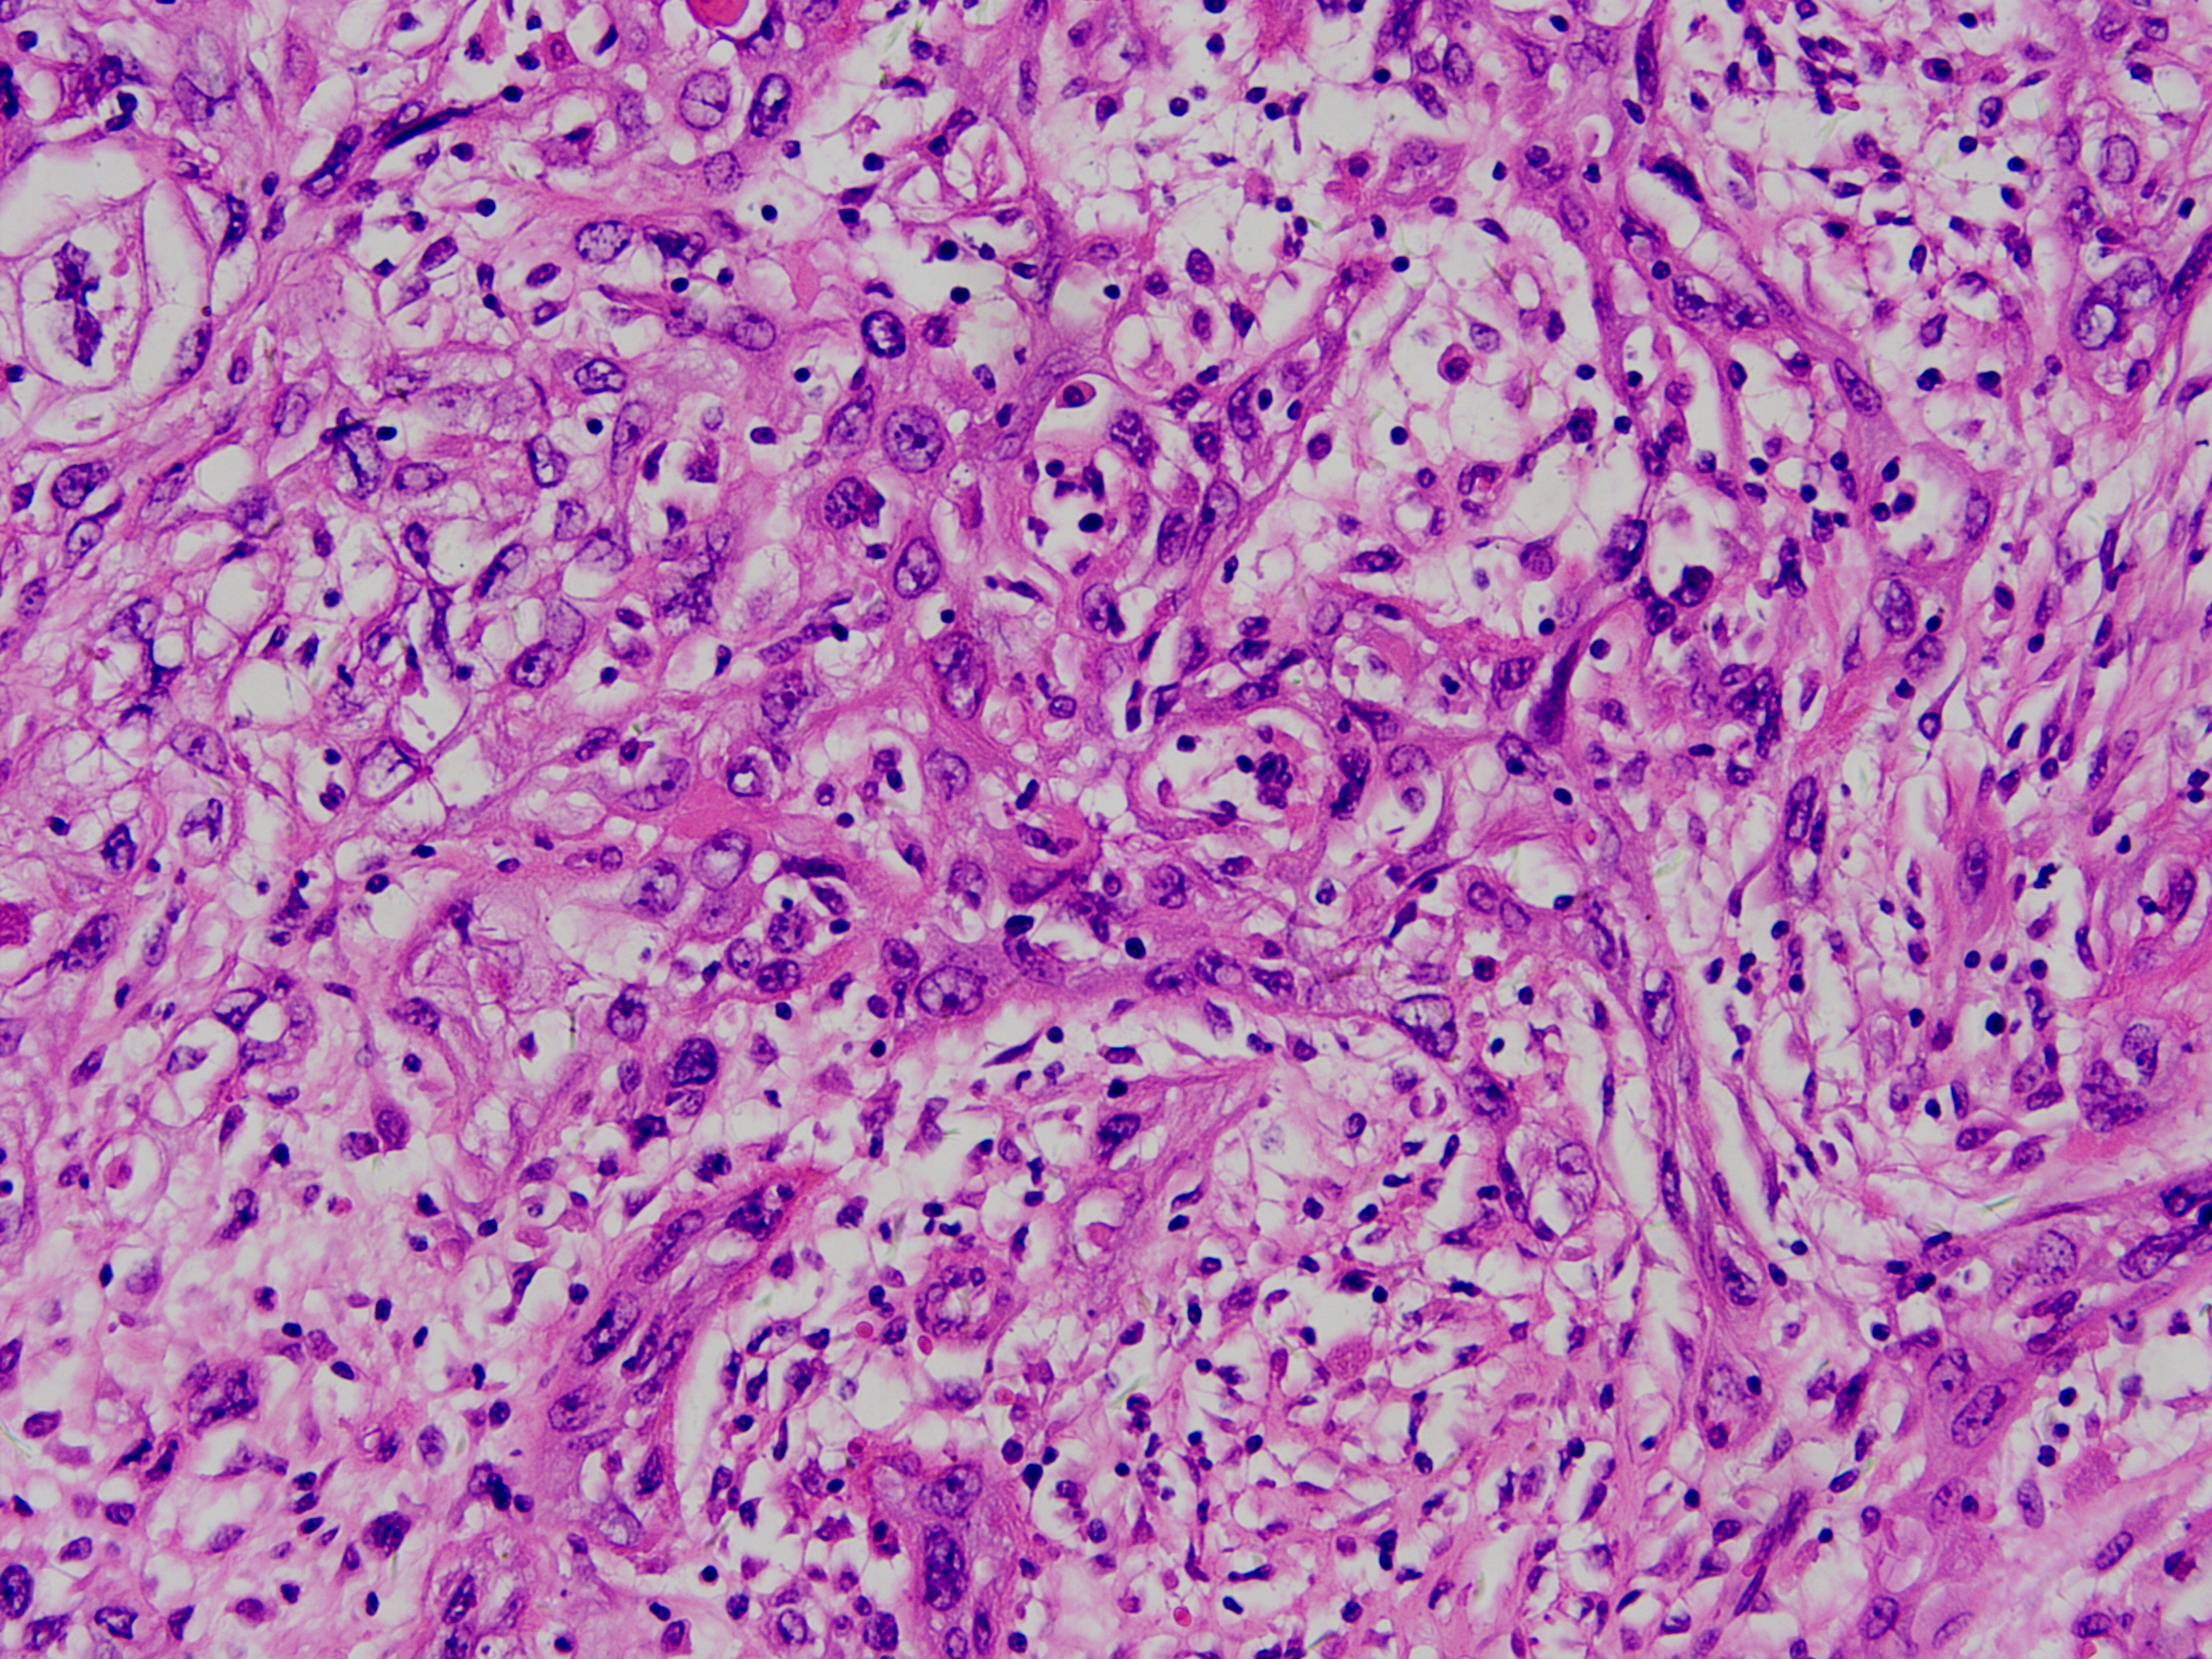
Above: 20x objective.
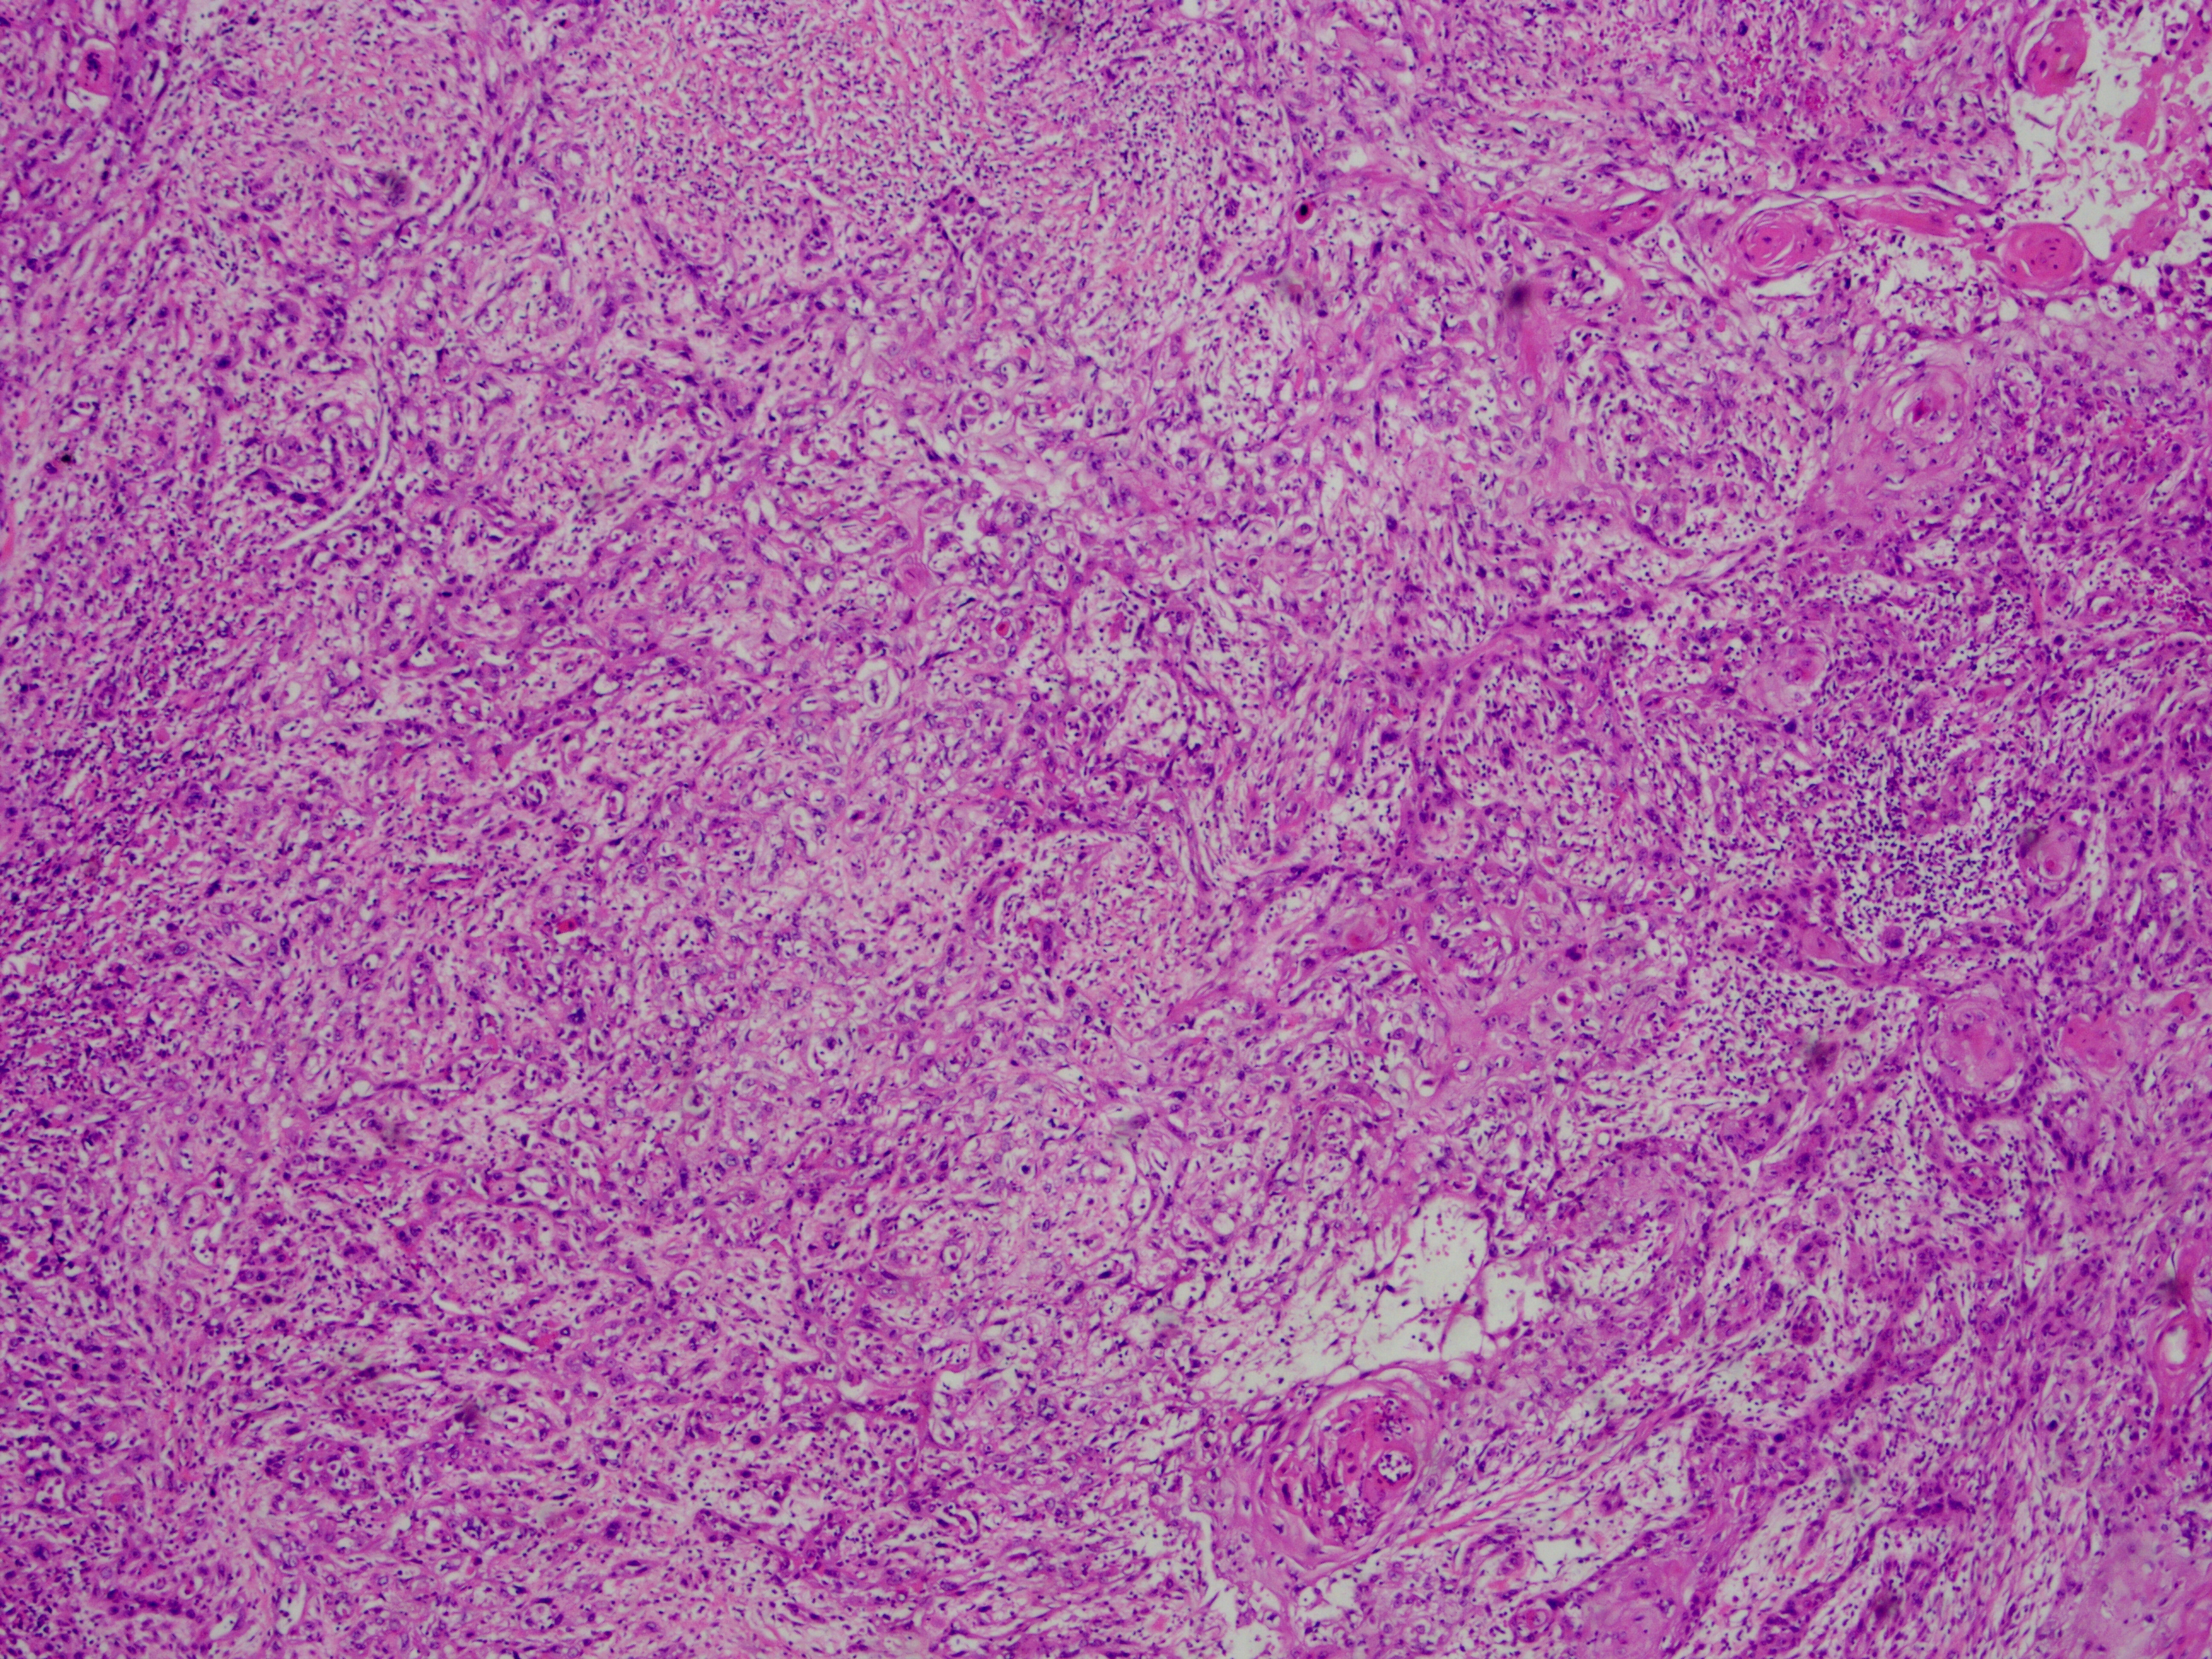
Above: 4x objective.
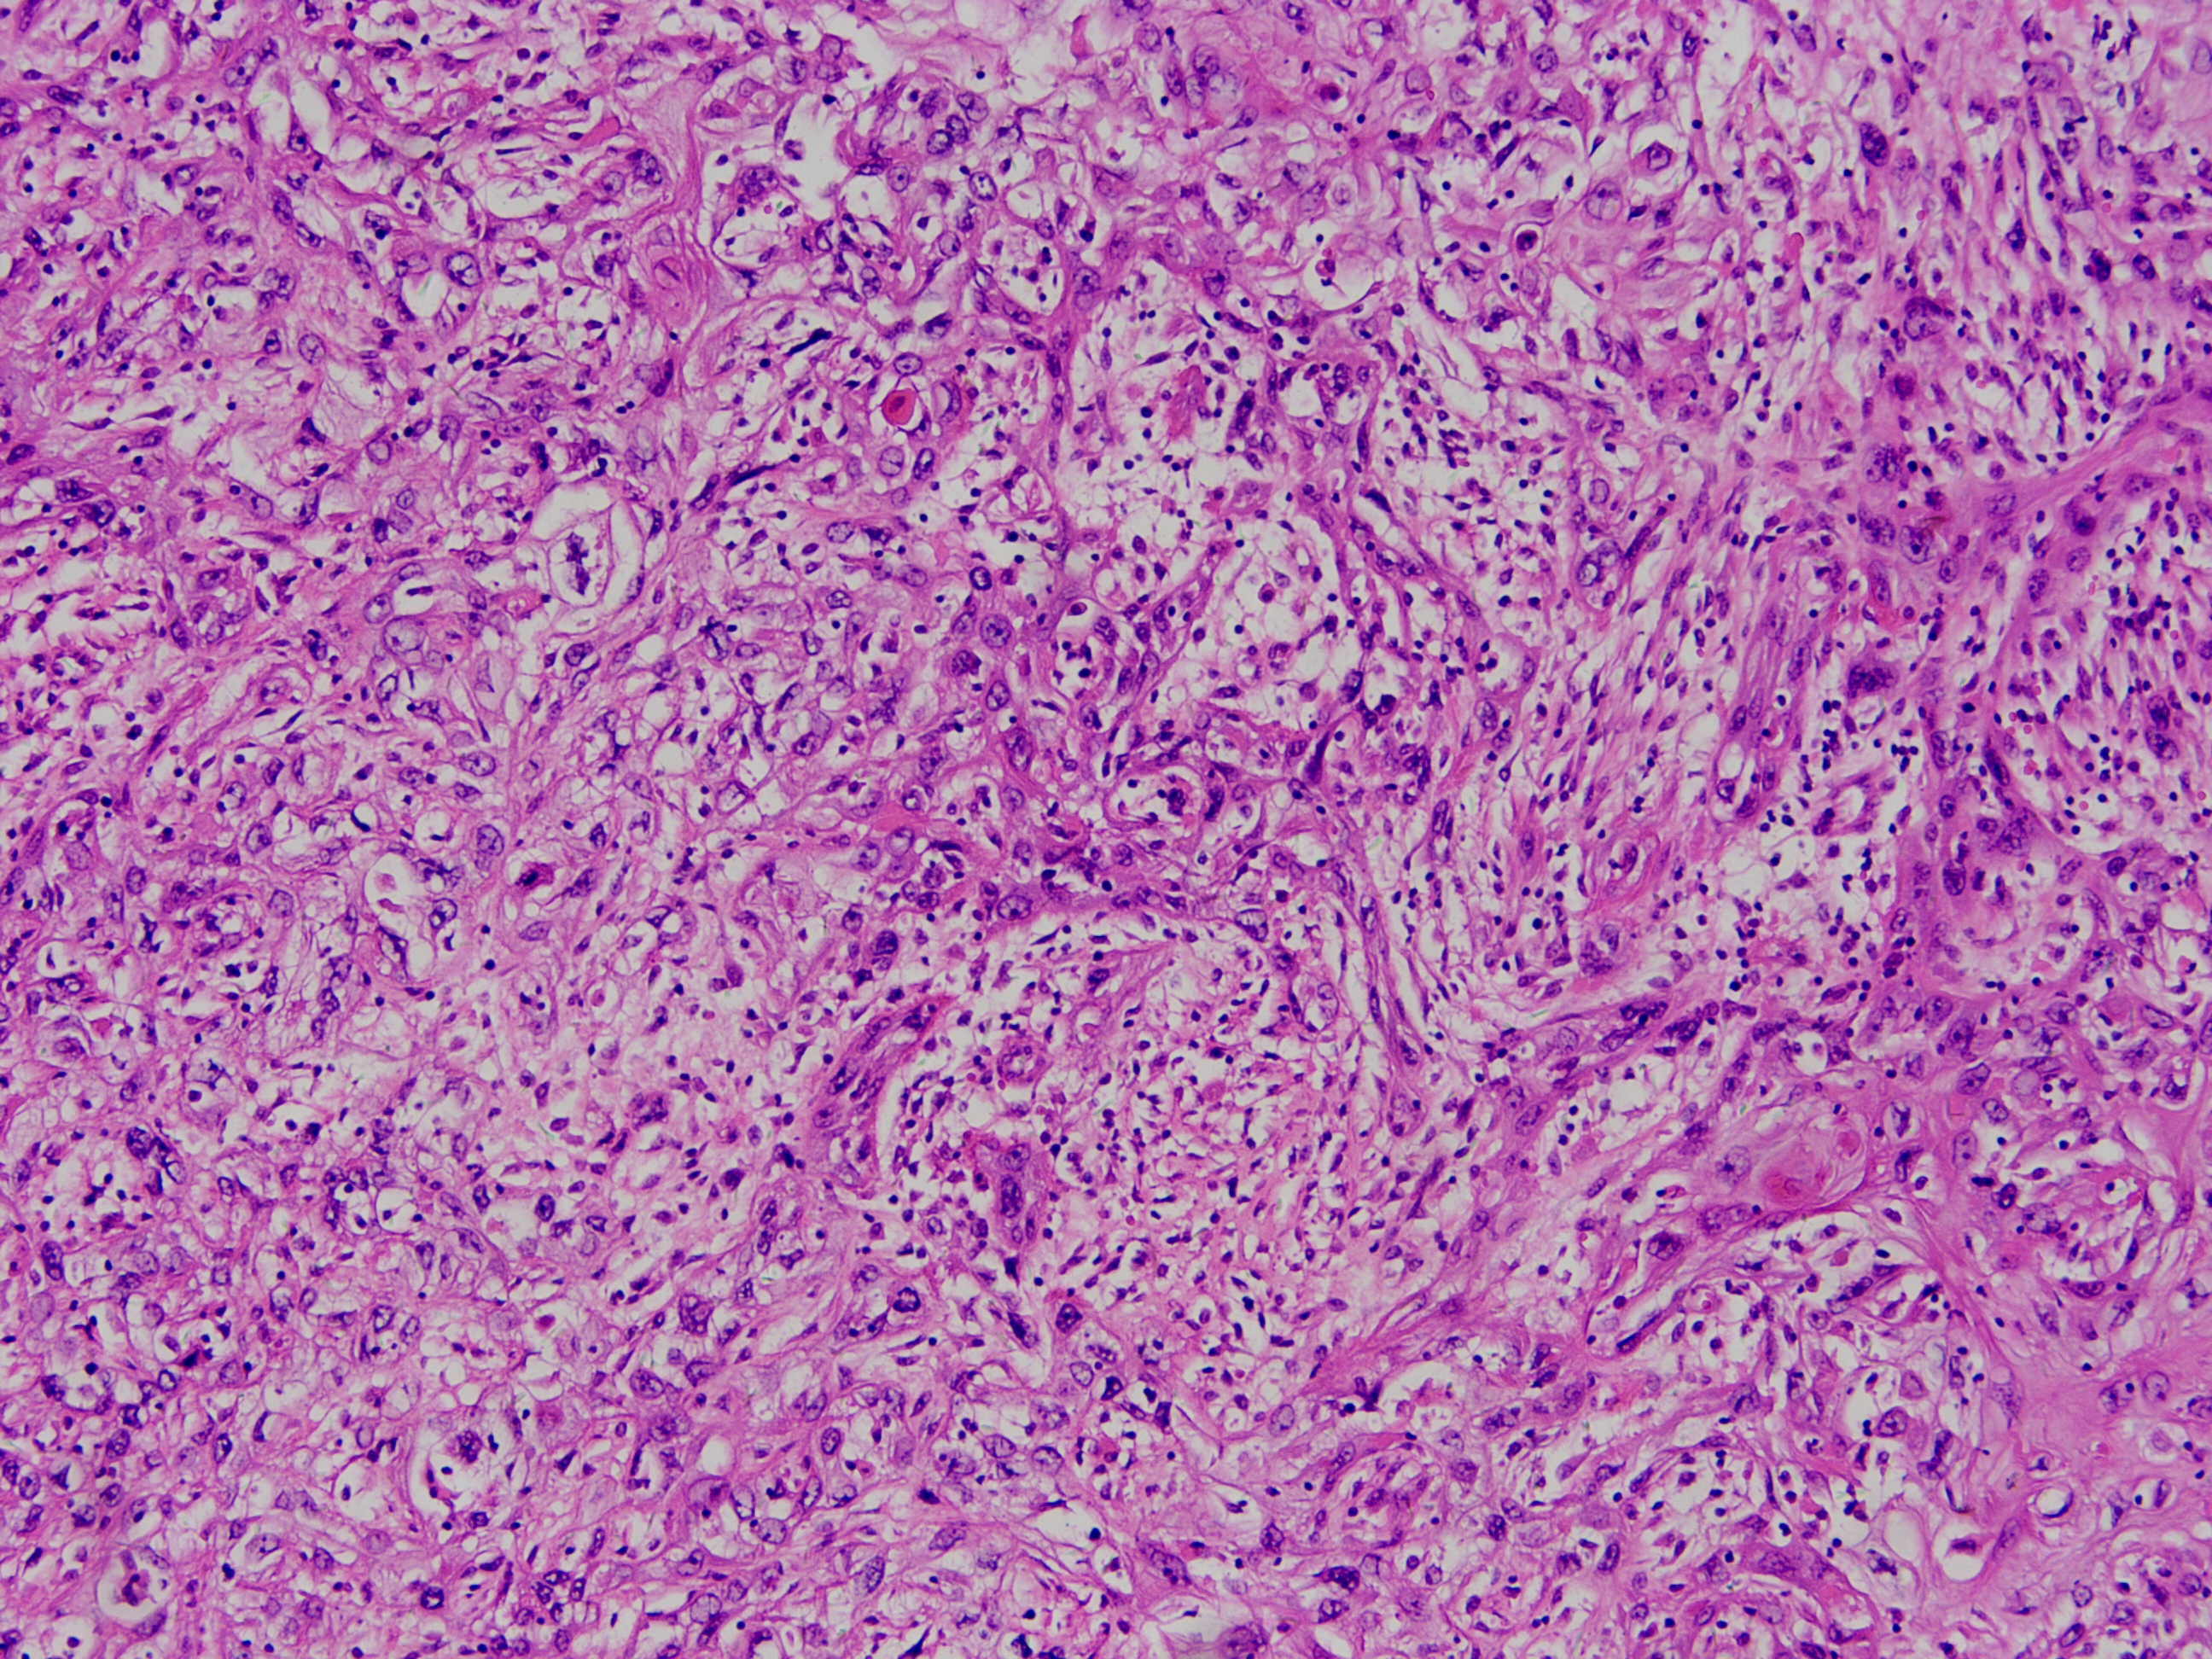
Above: 10x objective.
Three views of one area: a lesion removed from the oral cavity or oropharynx, stained with H&E, showing the lesion.
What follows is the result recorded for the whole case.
The patient's tumor was reported as poorly differentiated squamous cell carcinoma (G3).